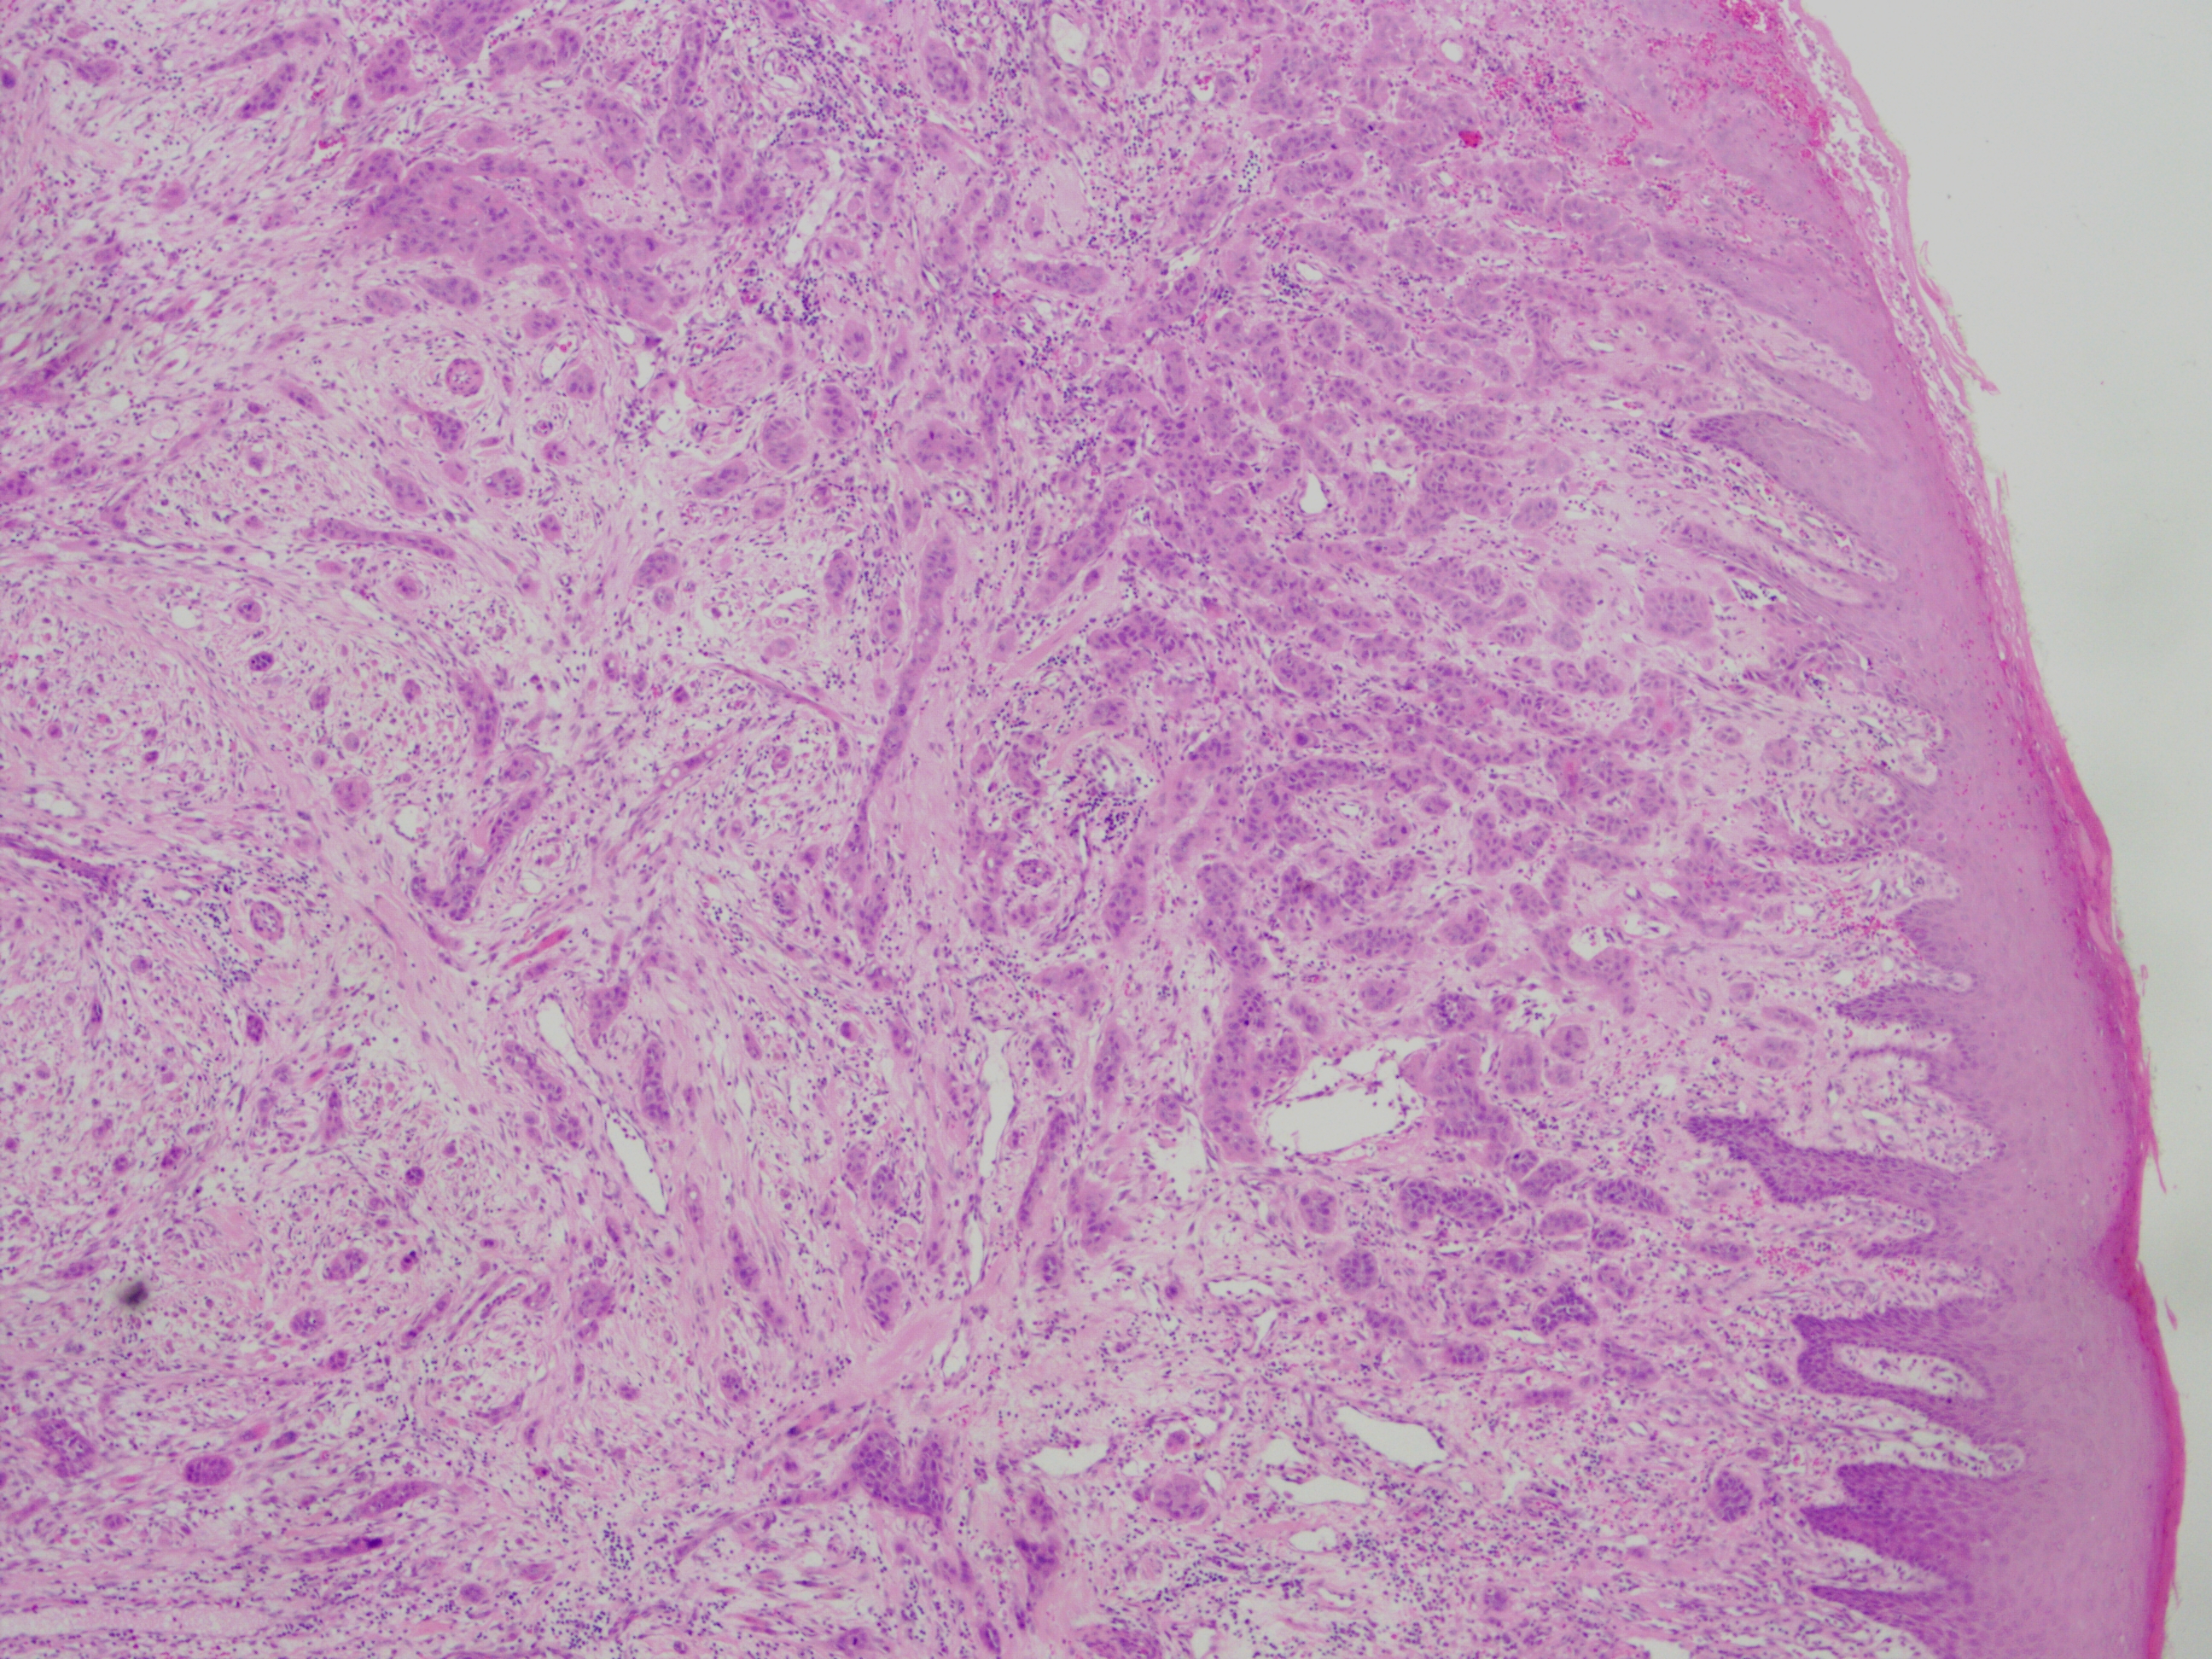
Image 1: H&E stain, original magnification ×40.
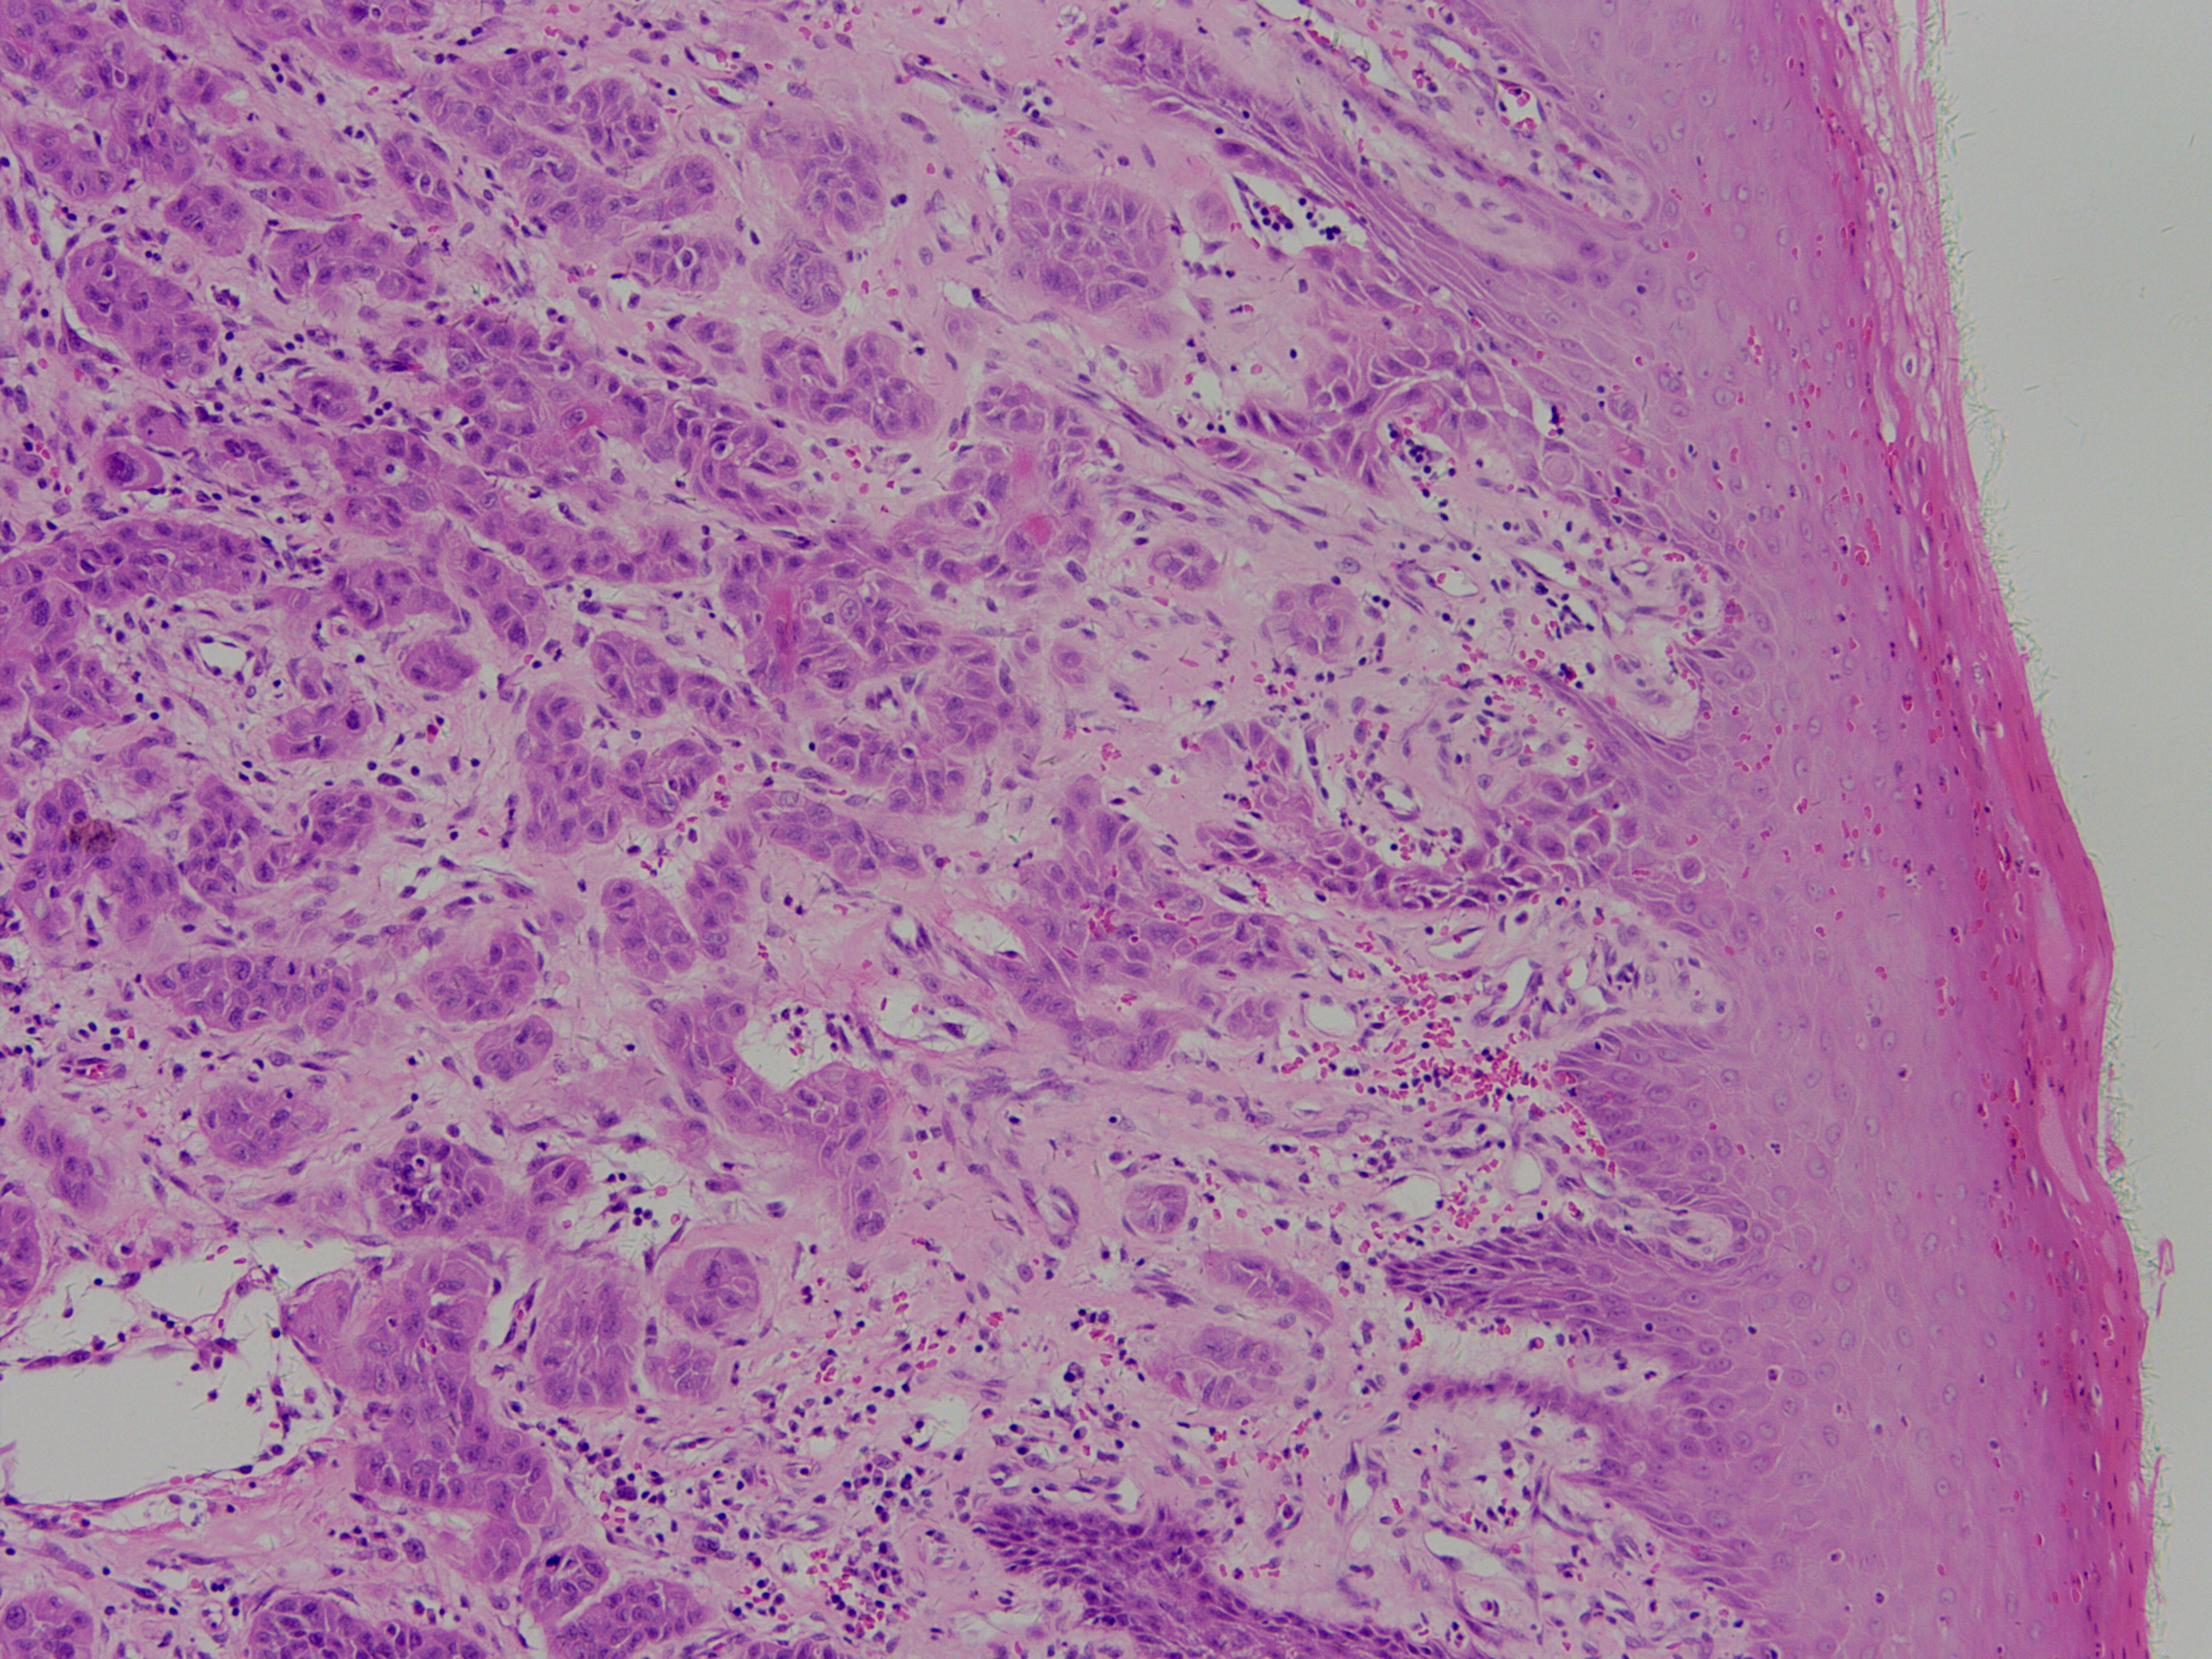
Image 2: H&E stain, original magnification ×100.
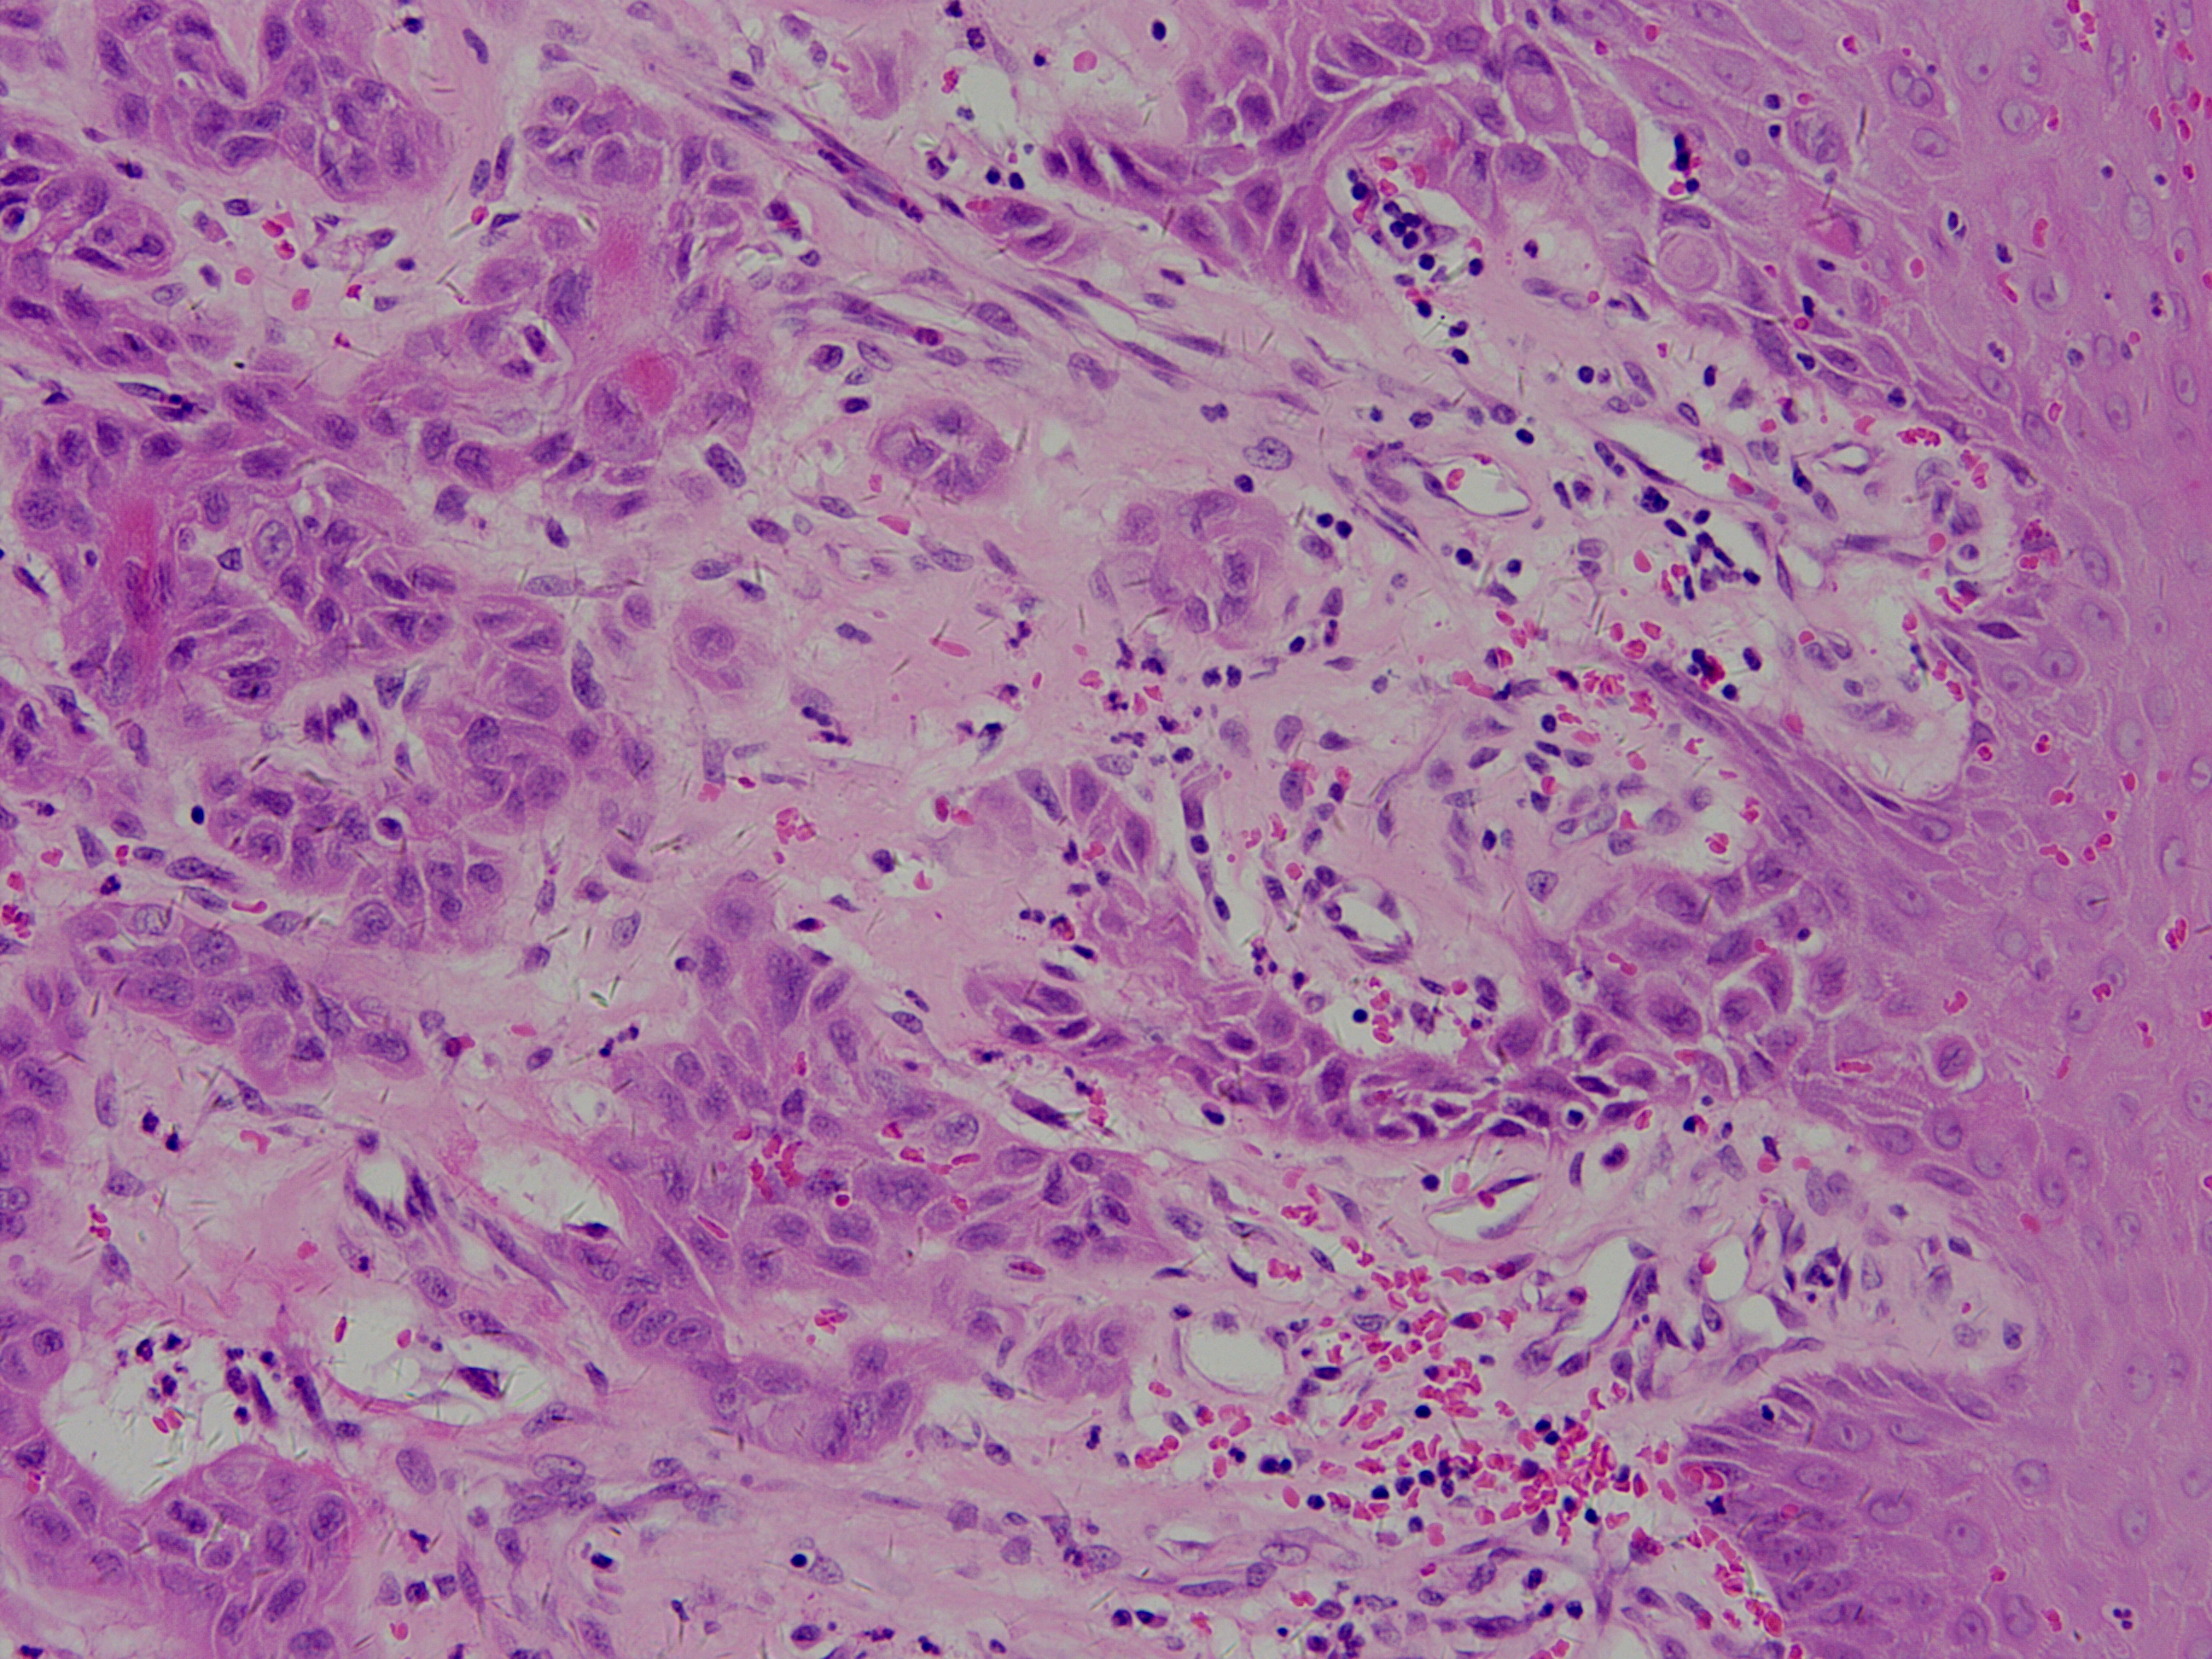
Image 3: H&E stain, original magnification ×200.
Three microscope photos: a lesion removed from the tongue, stained with H&E, showing the lesion.
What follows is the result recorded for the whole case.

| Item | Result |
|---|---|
| Diagnosis | oral squamous cell carcinoma |
| Tumor differentiation | poorly differentiated |